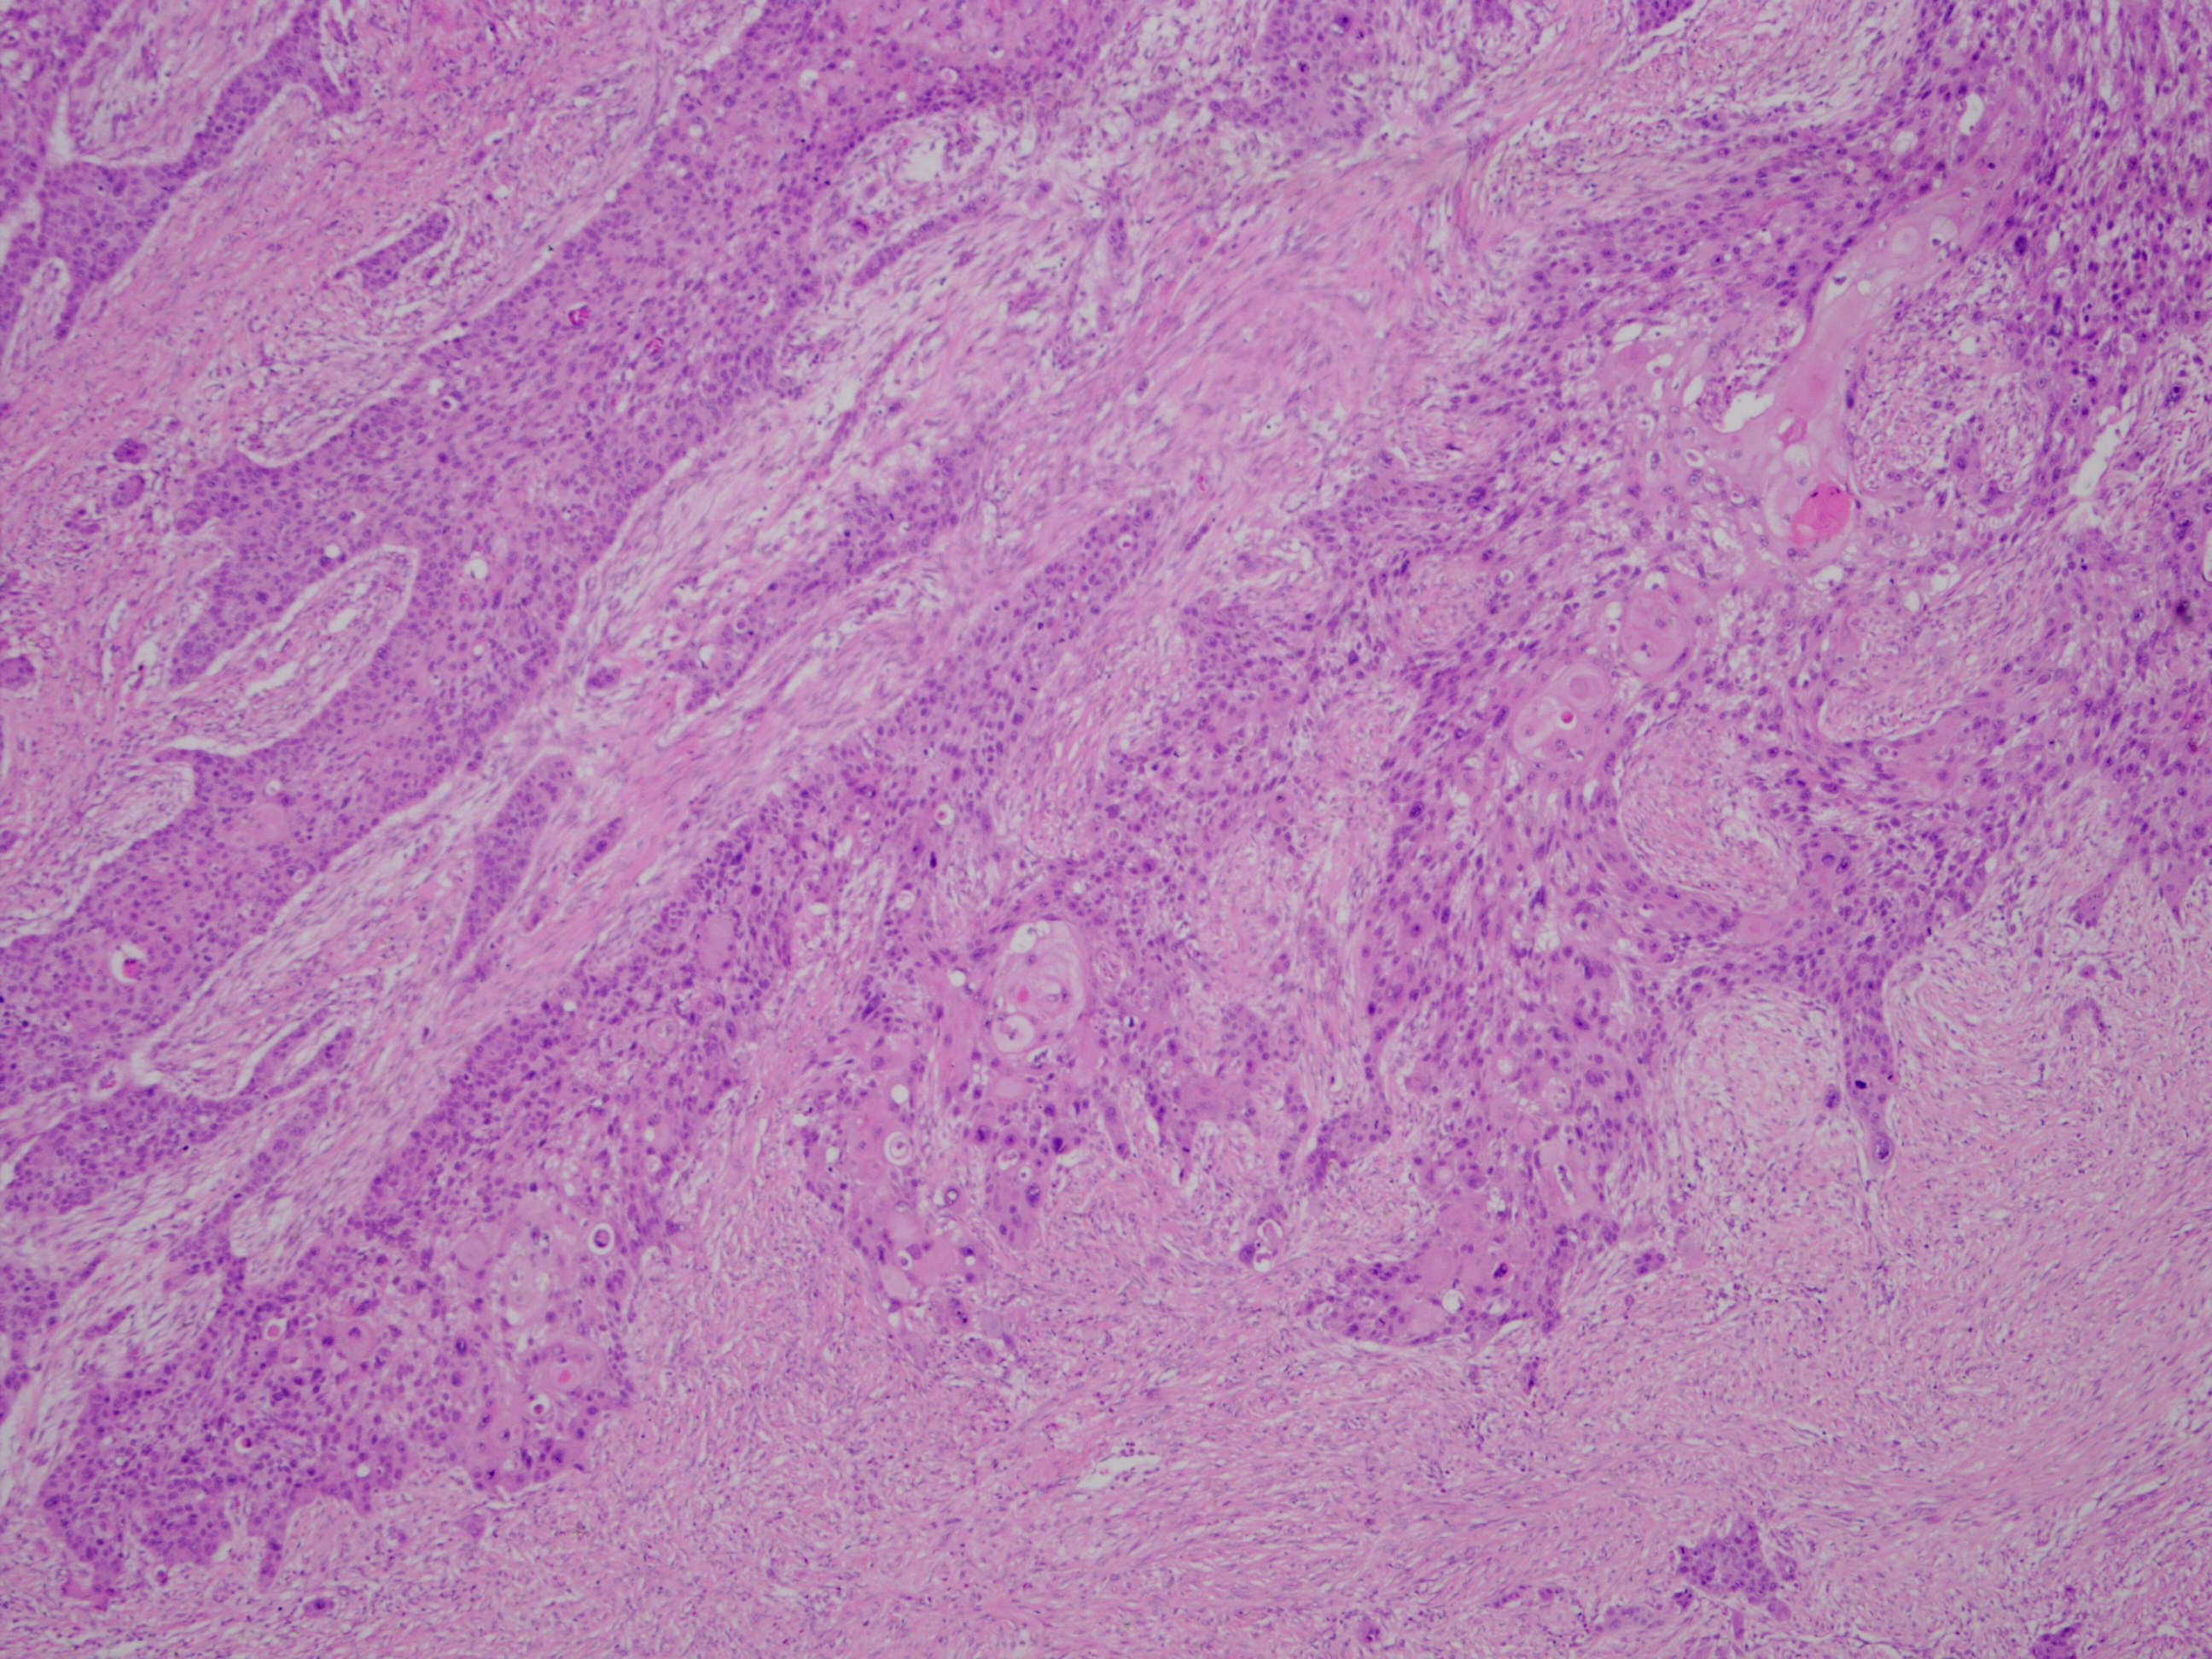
View 1: 4x objective.
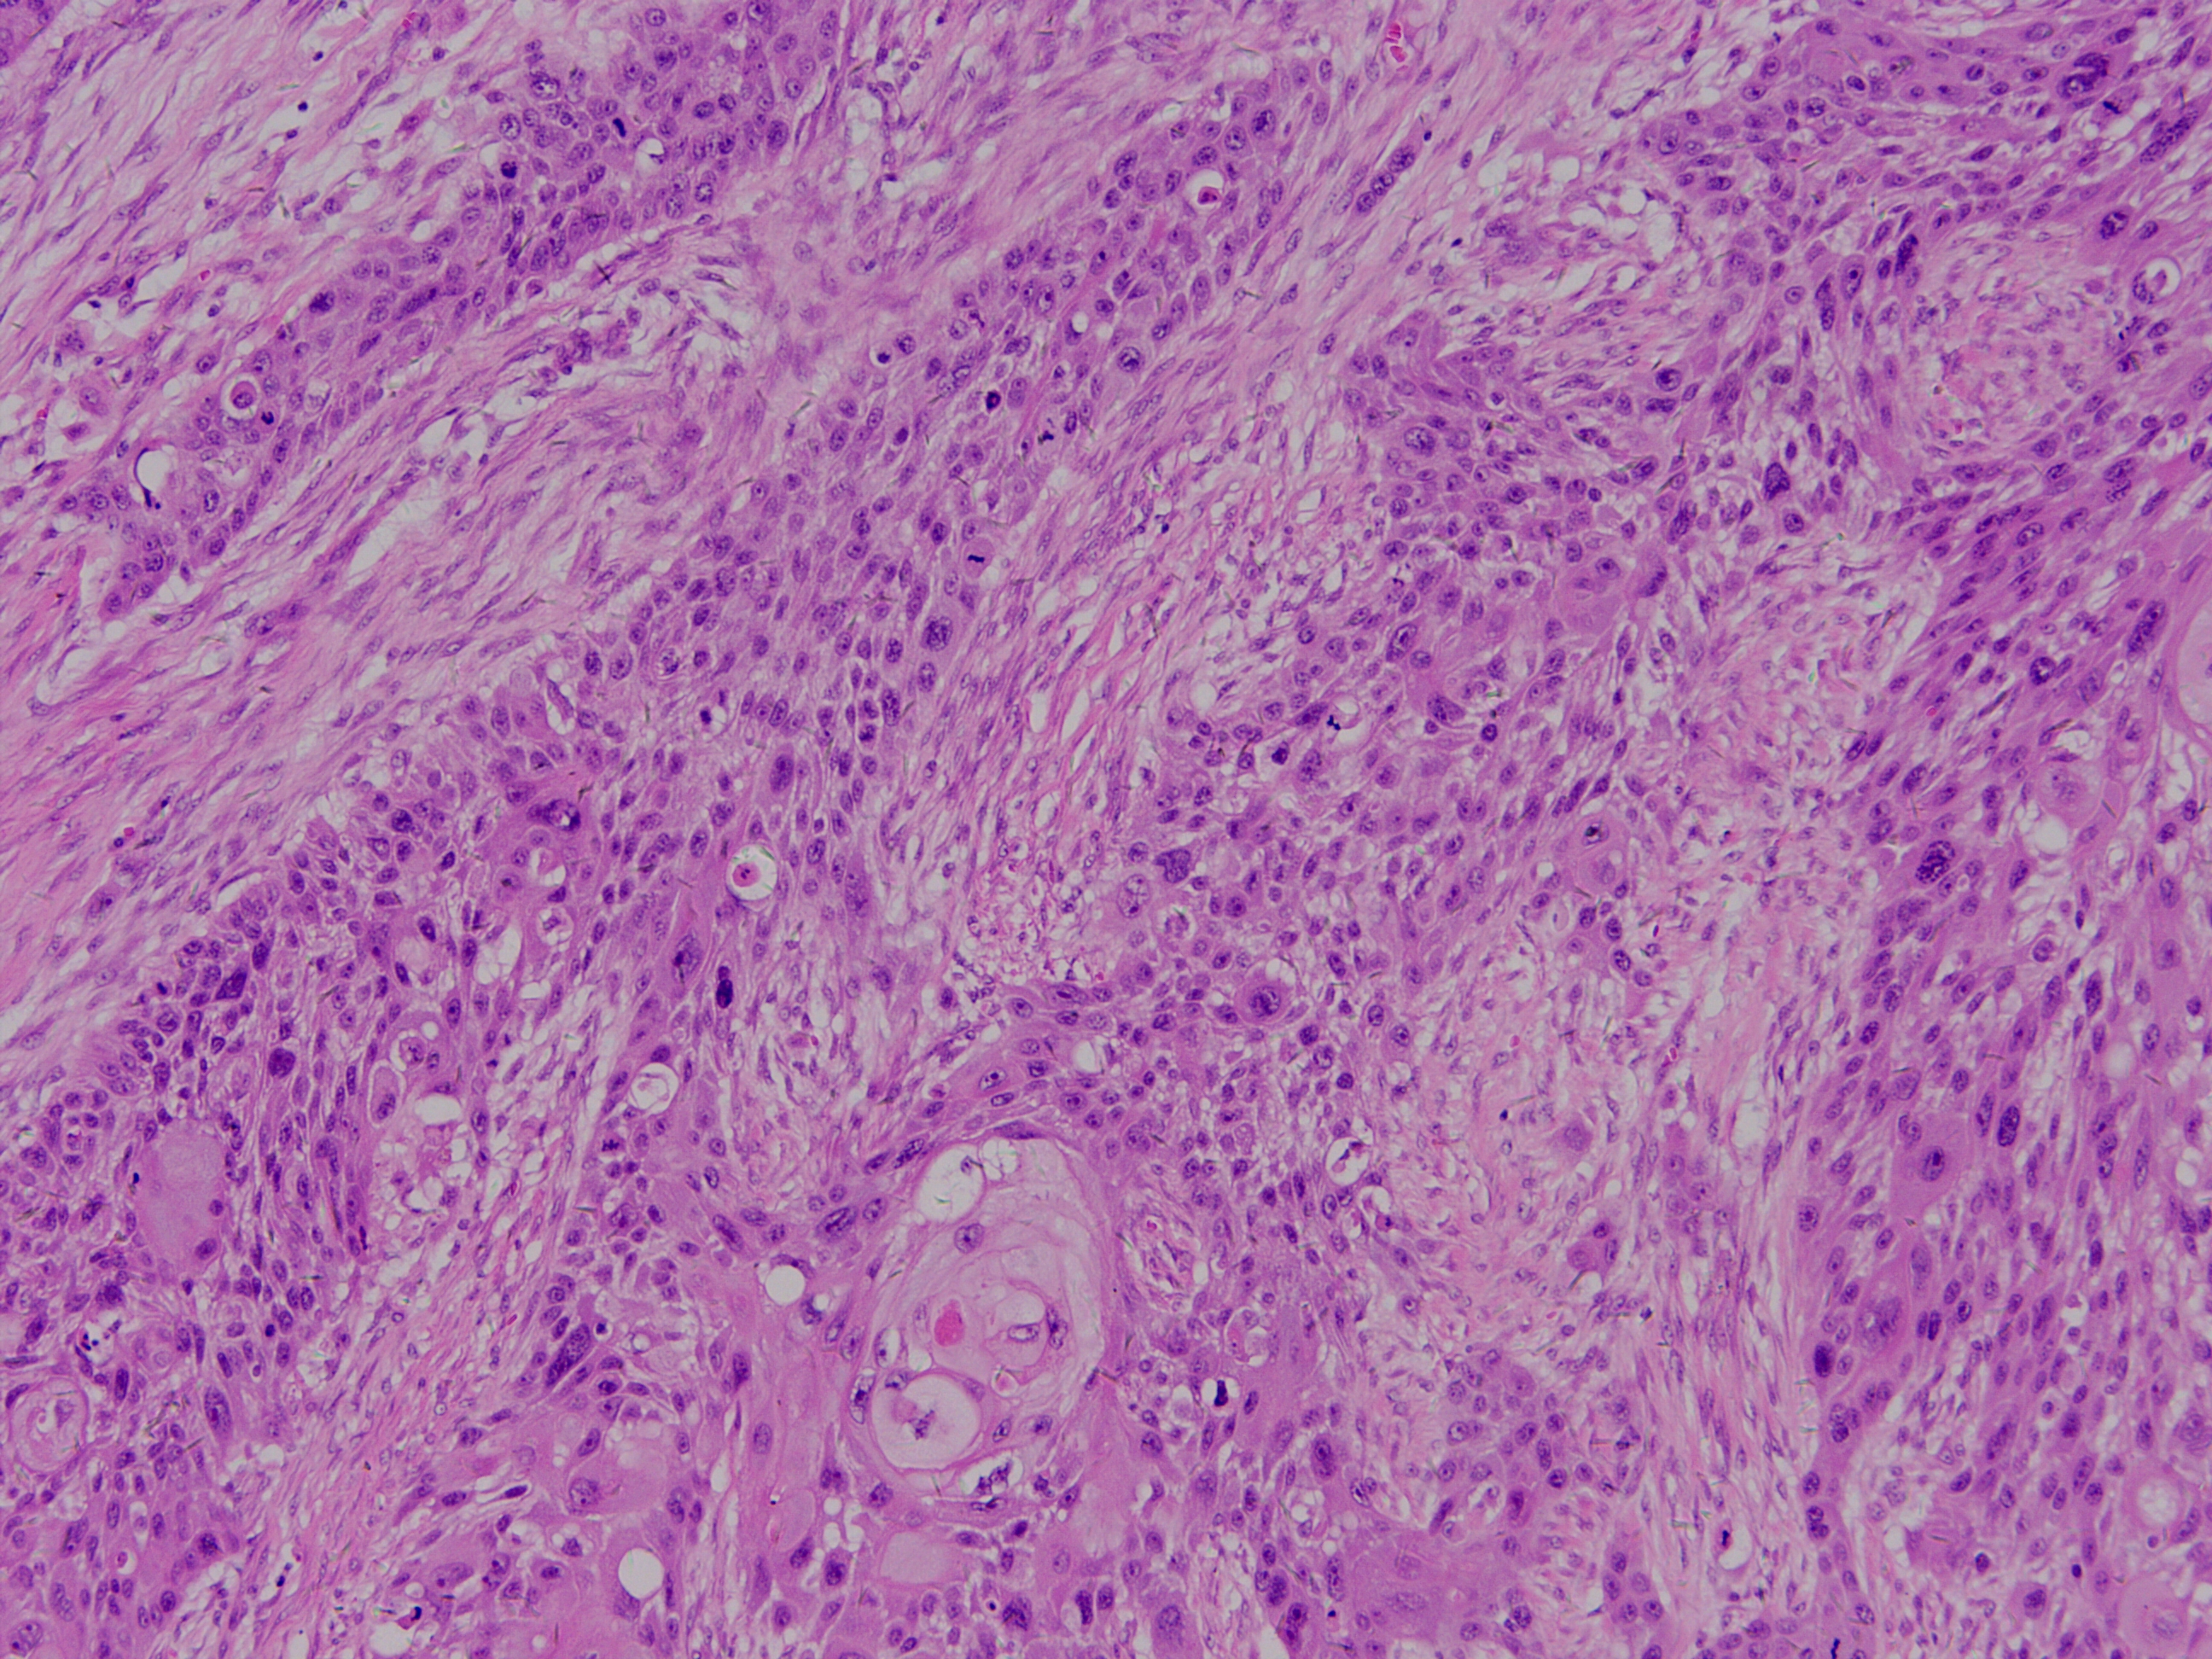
View 2: 10x objective.
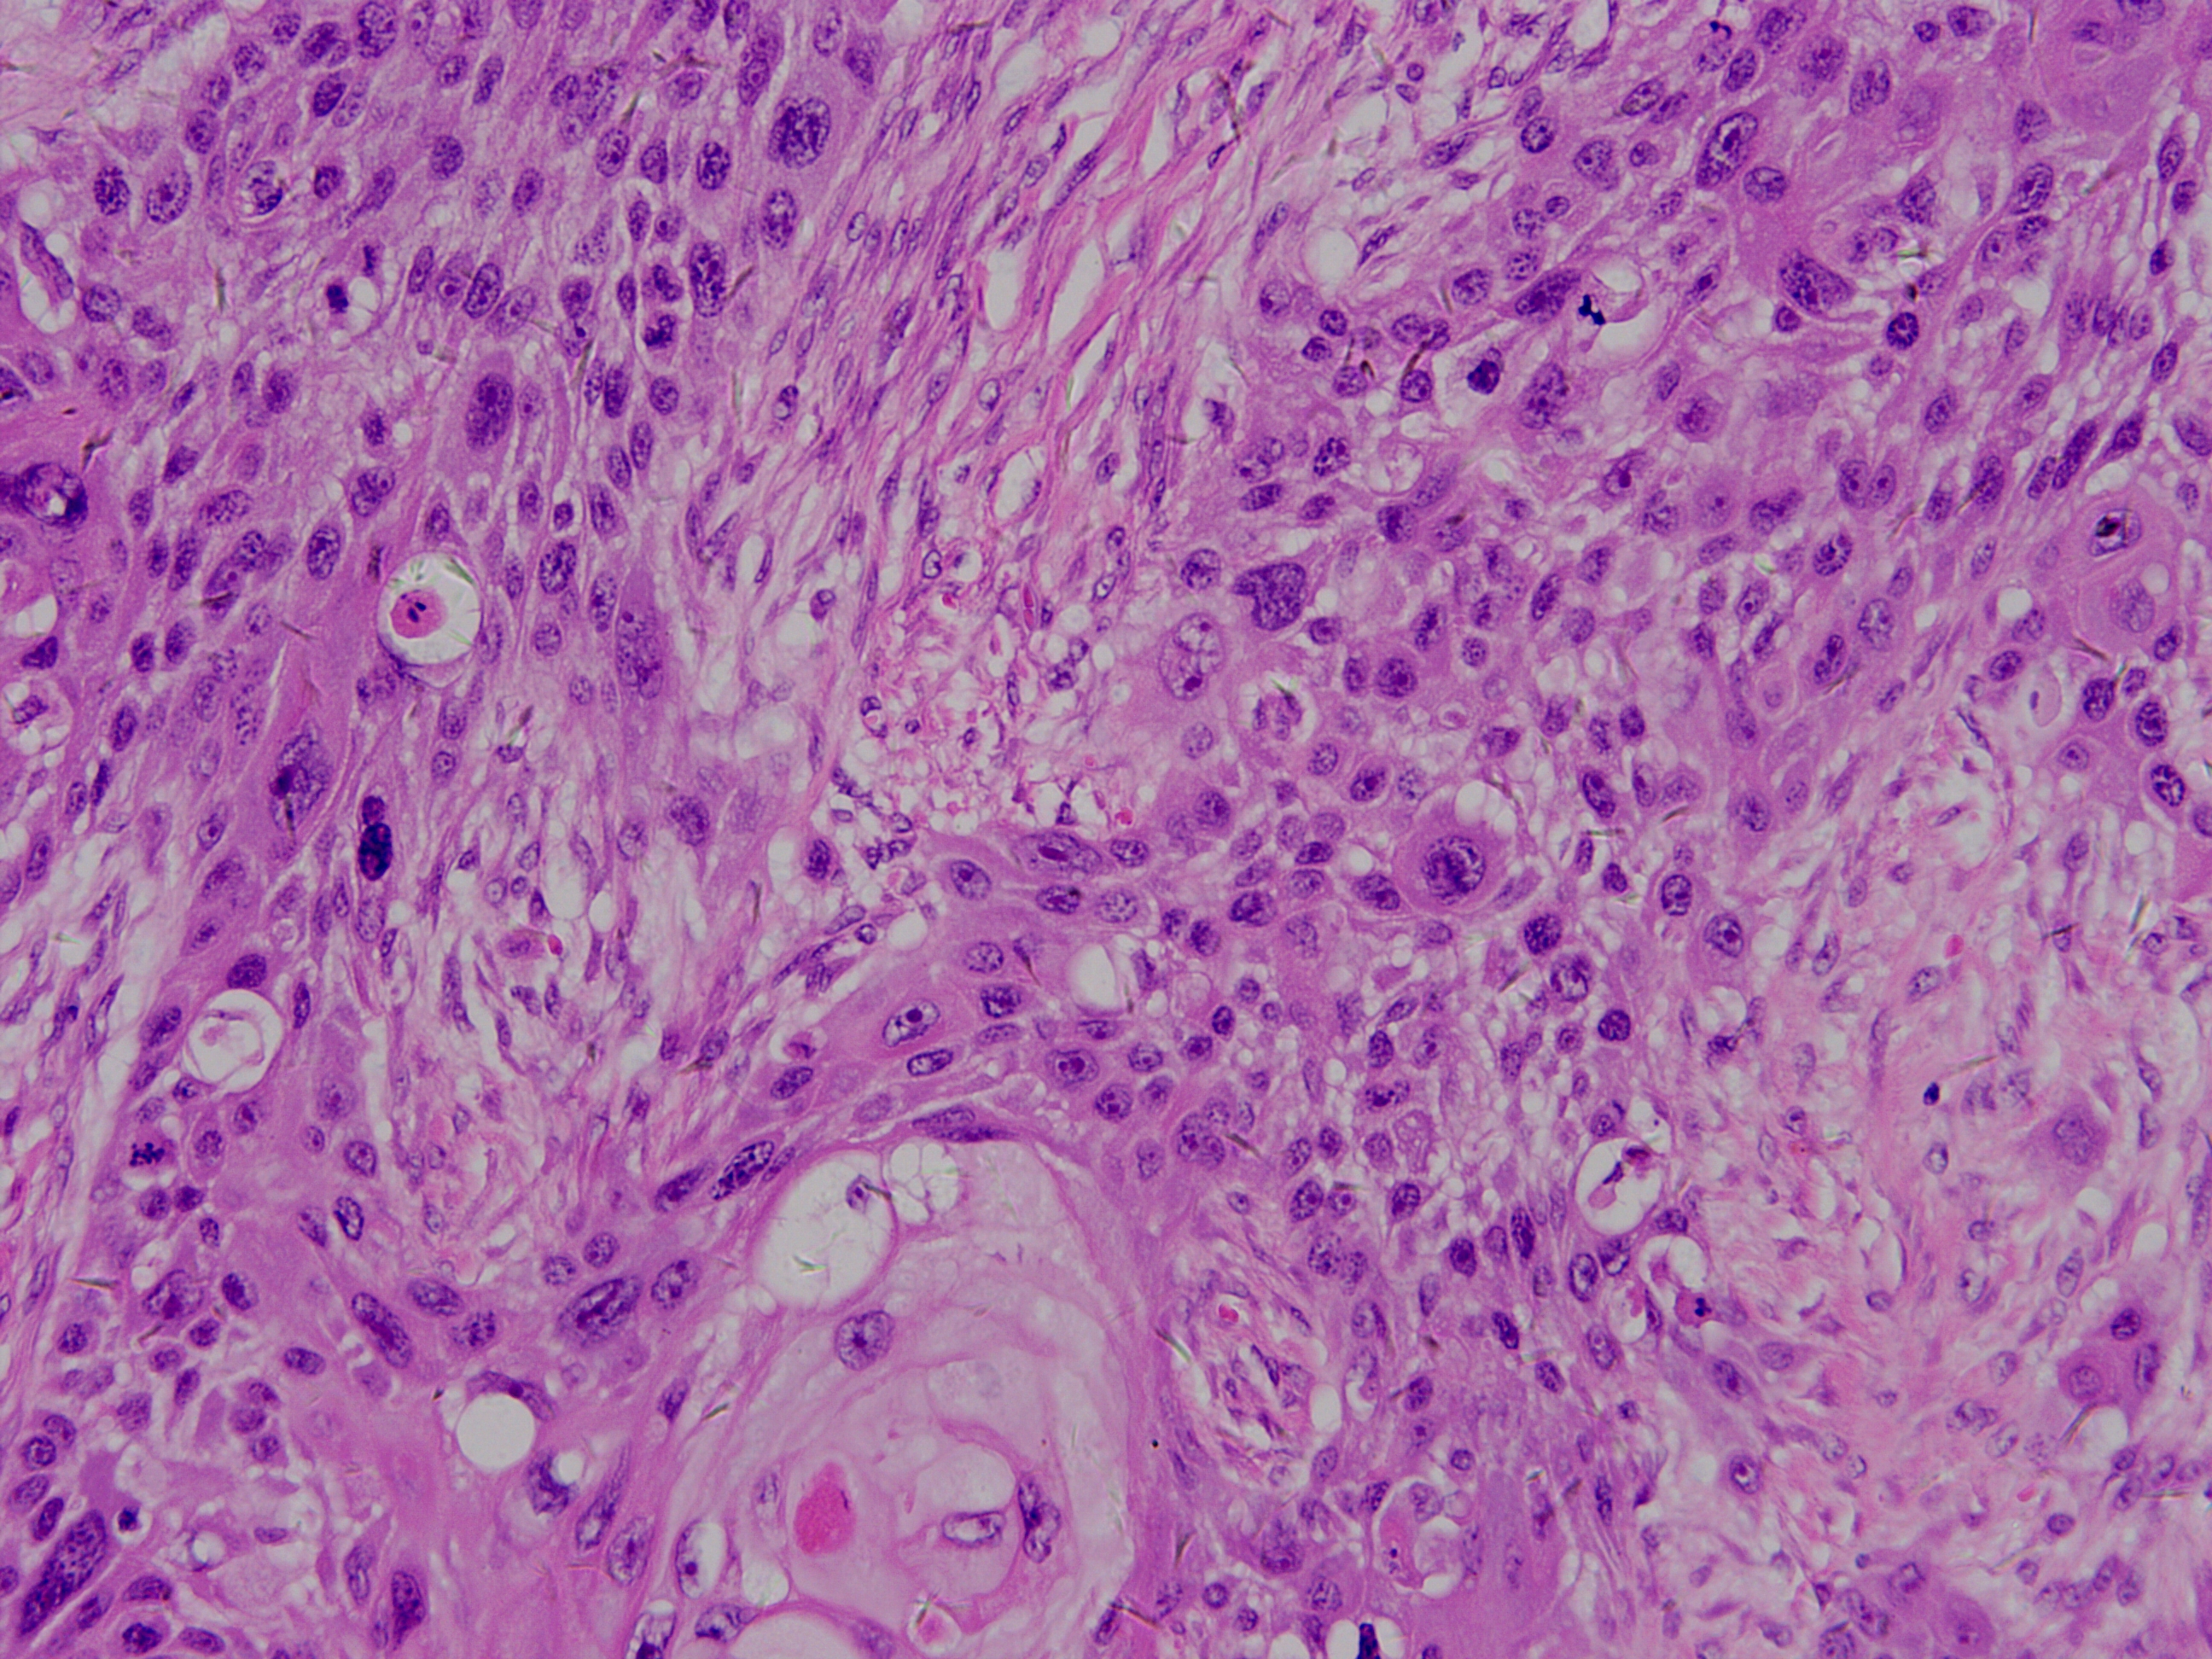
View 3: 20x objective.
Paraffin section from the gingiva or jaw, H&E: three microscope photos from the central part of the tumor.
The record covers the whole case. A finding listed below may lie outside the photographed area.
The diagnosis is moderately differentiated oral squamous cell carcinoma. The patient's record lists regional lymph node metastasis. The record does not list intravascular tumor emboli or perineural invasion. The record gives the surgical margin as negative.